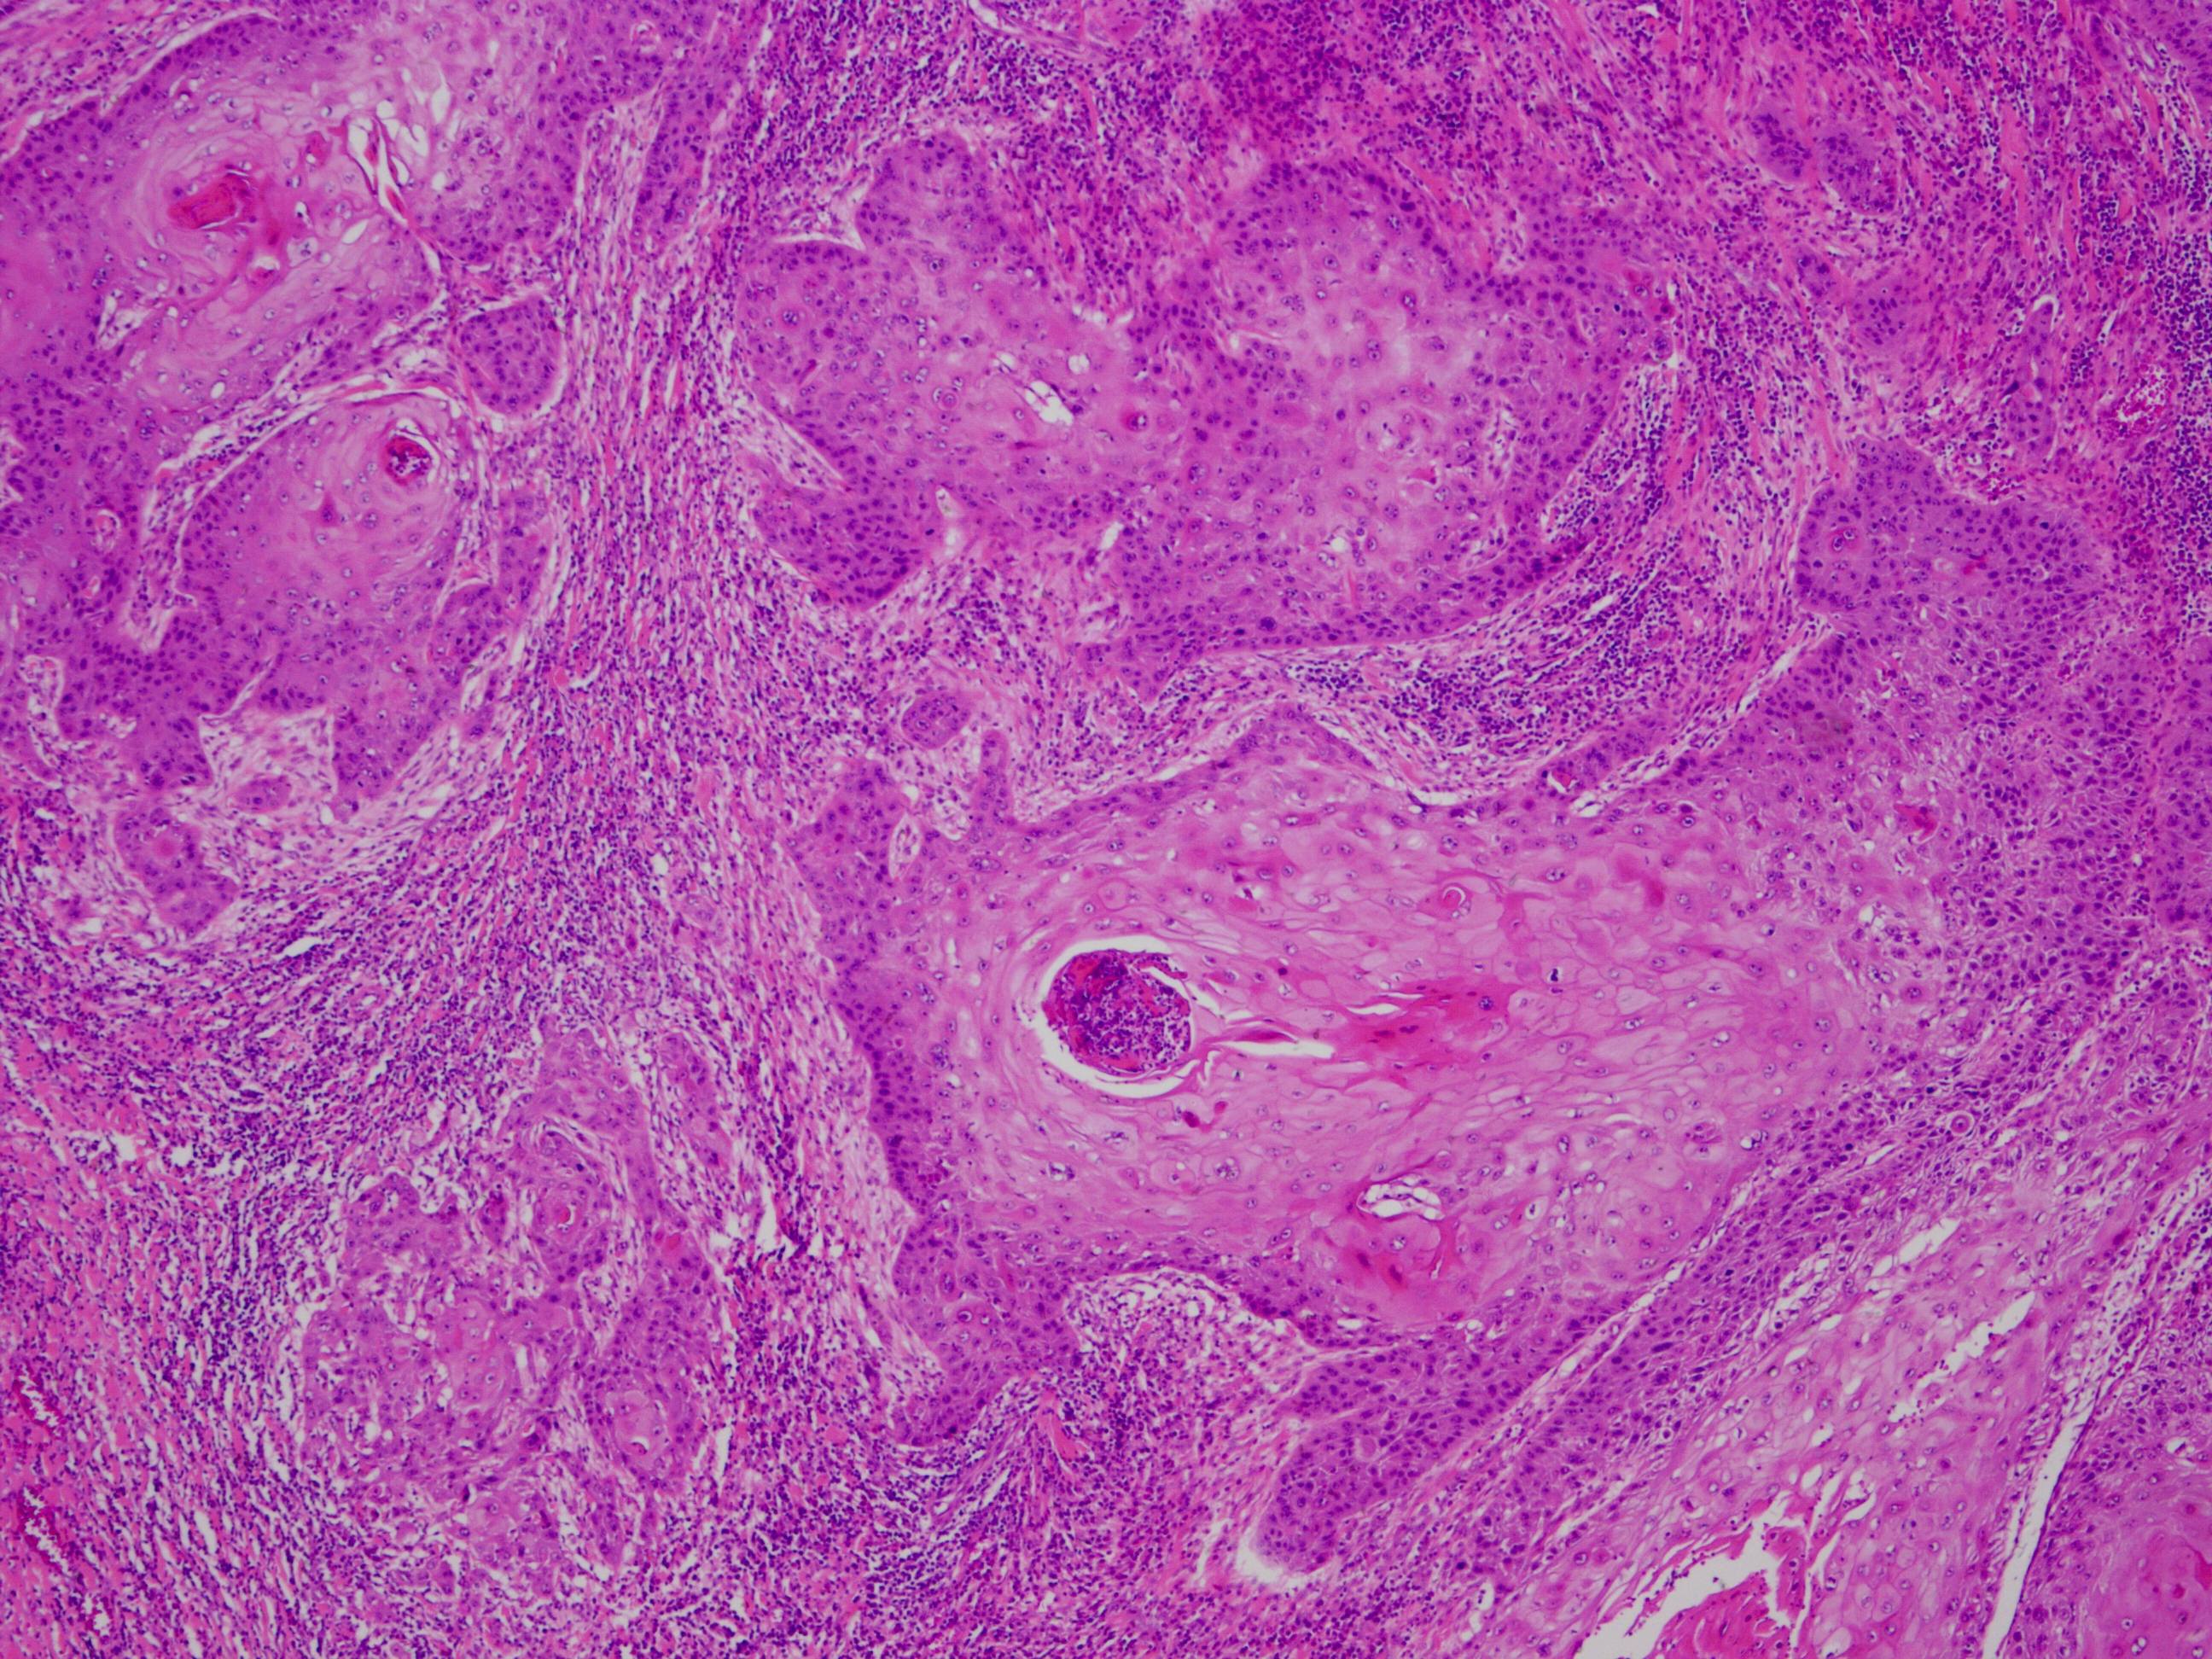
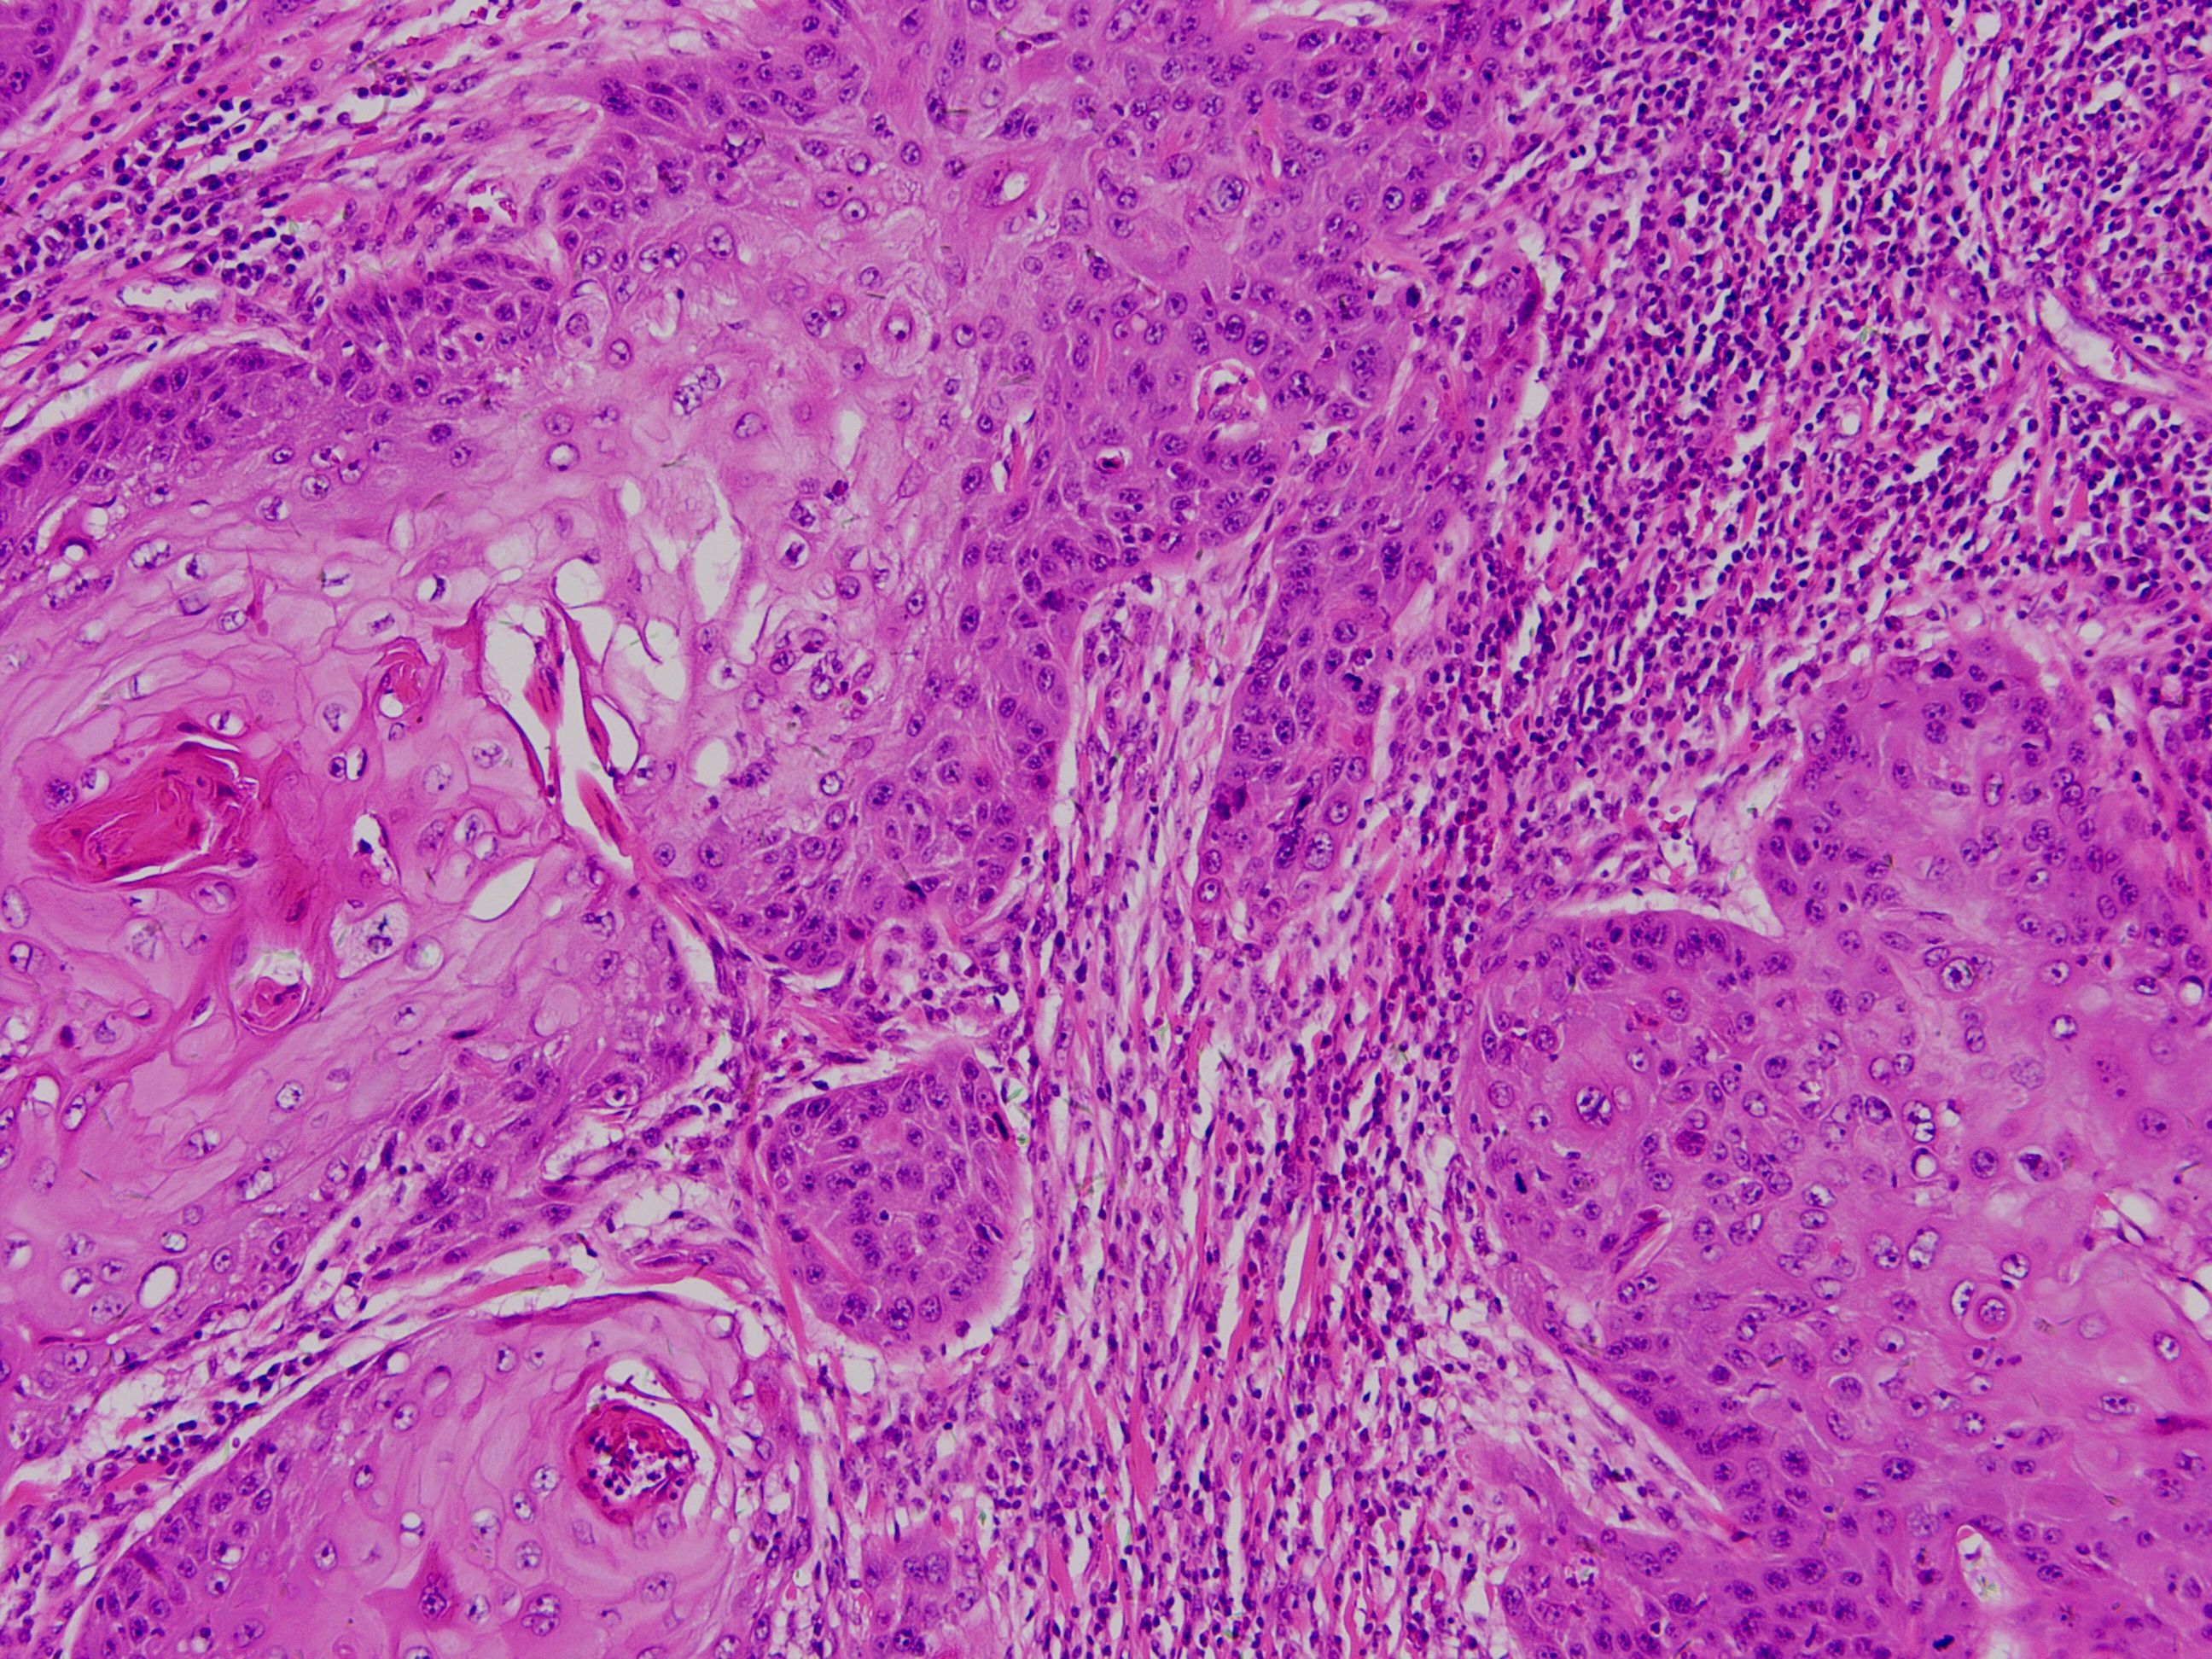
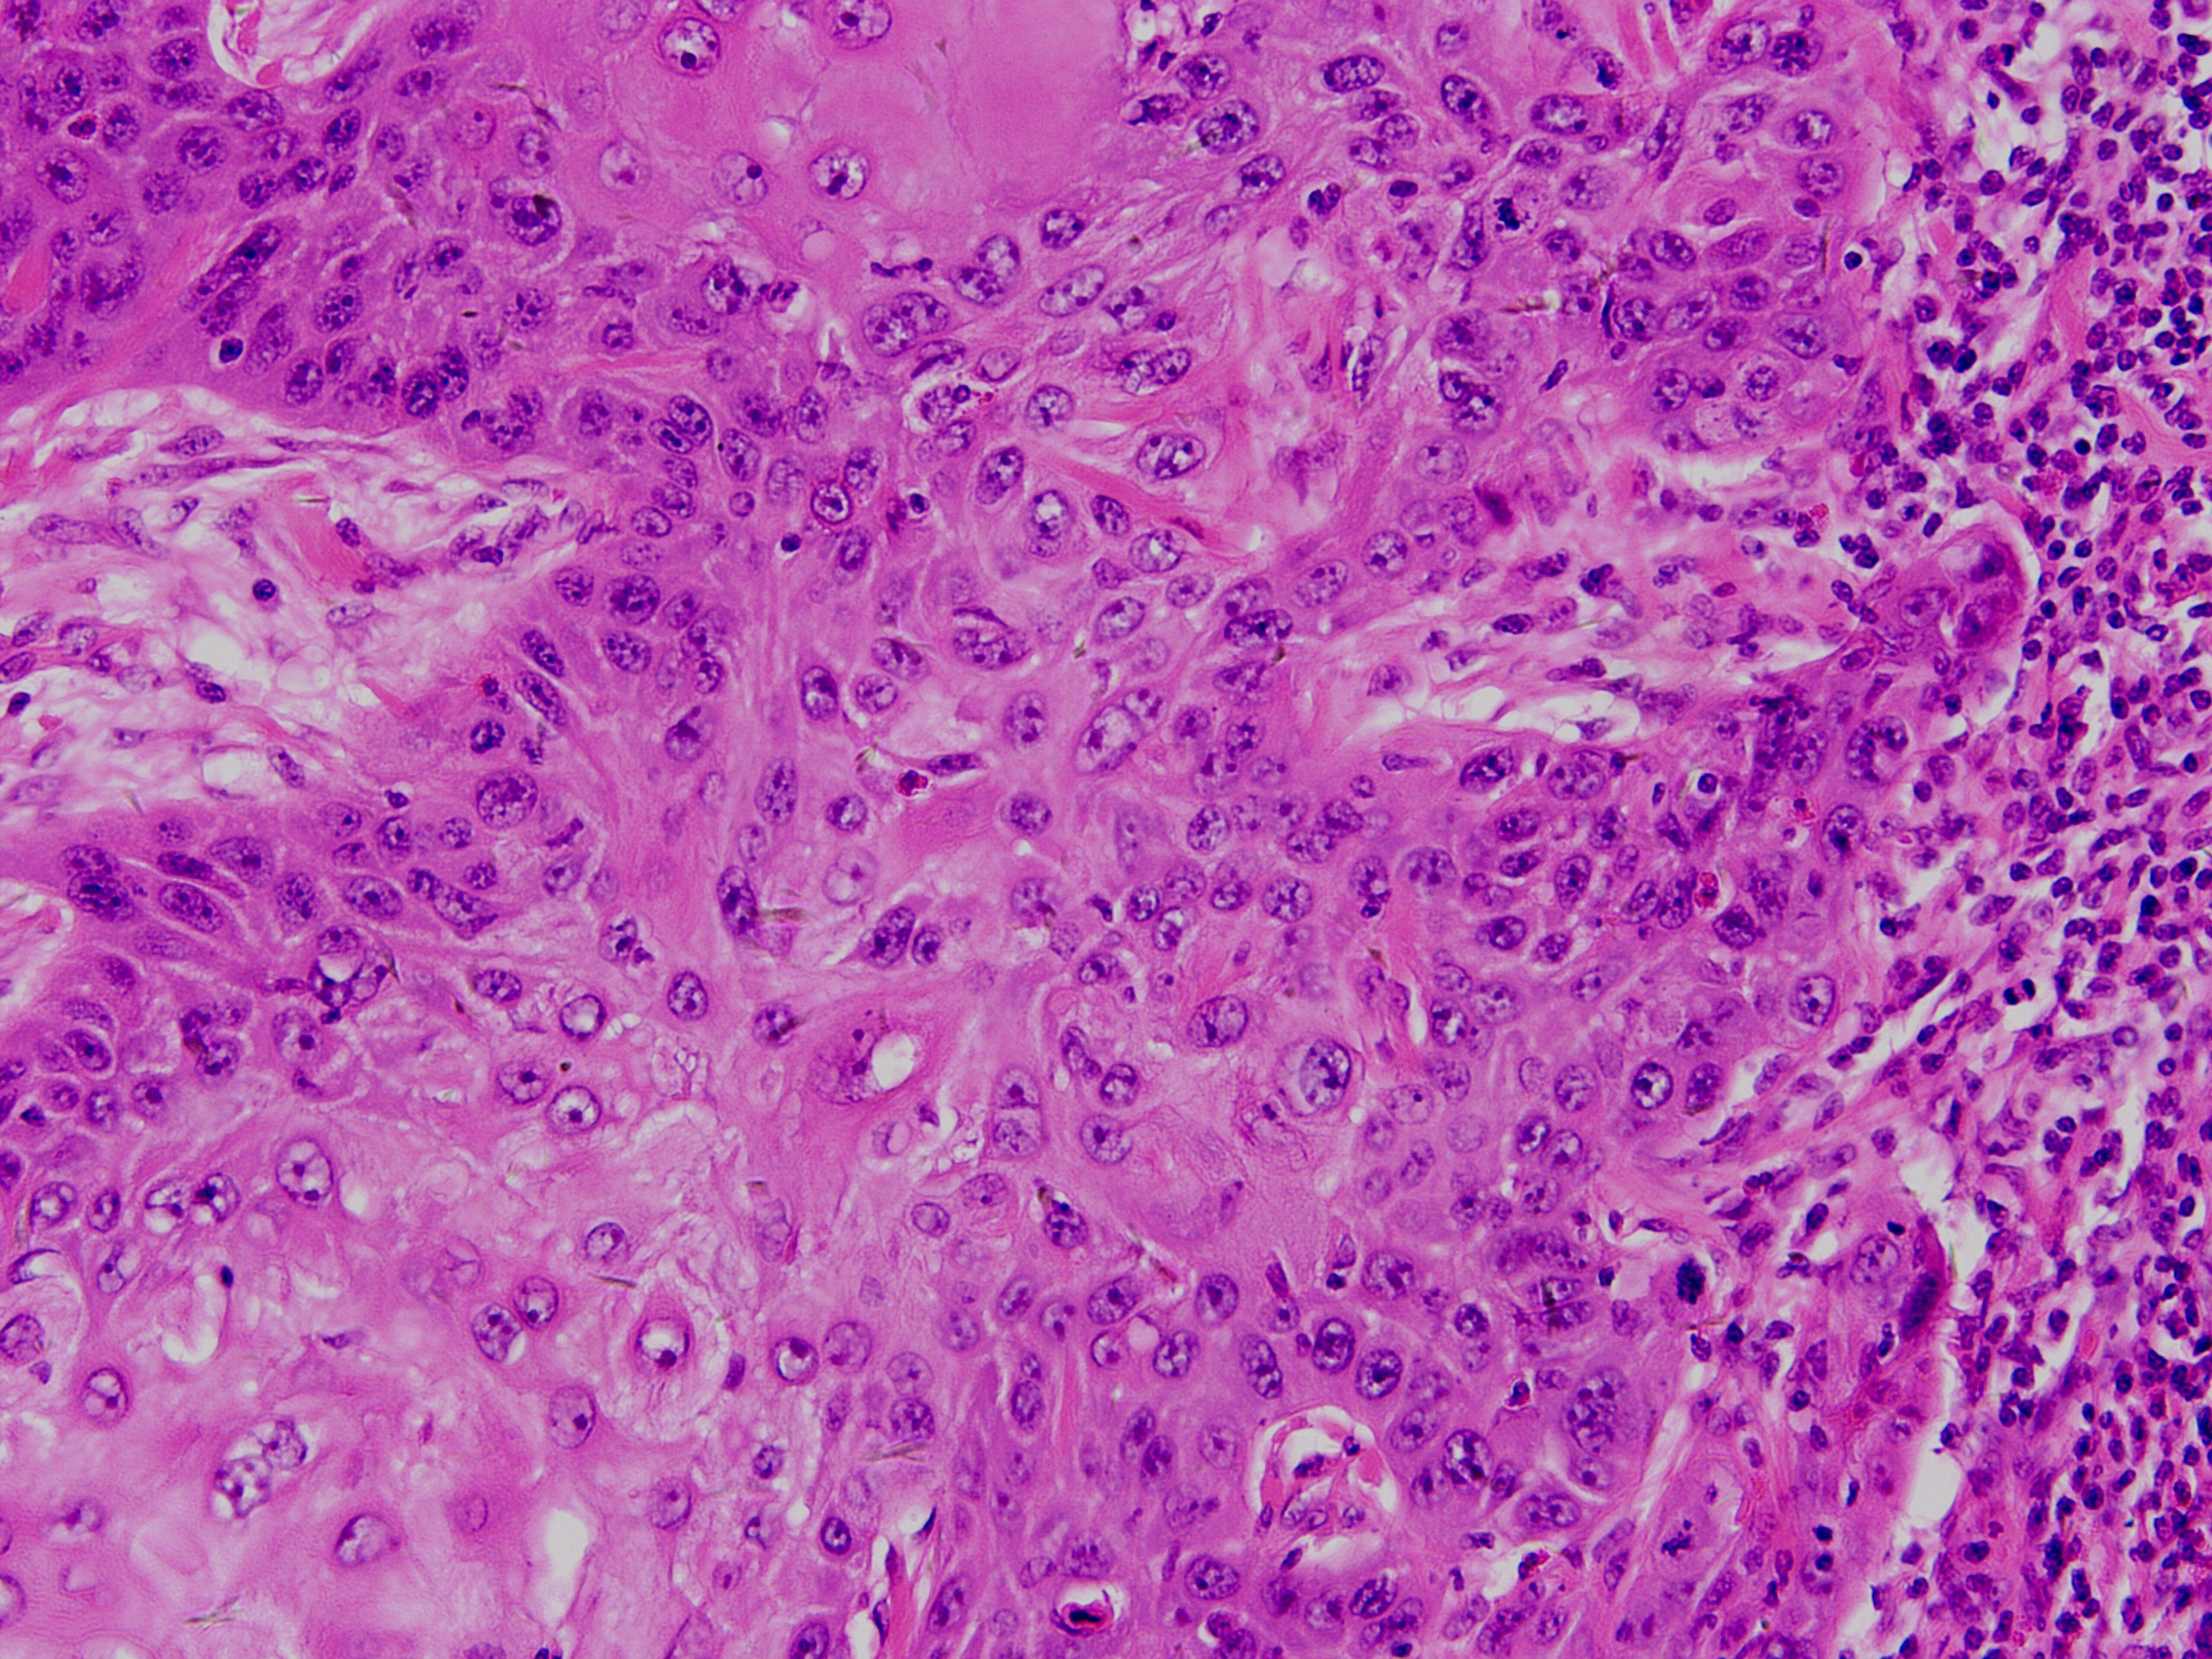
Paraffin section from the gingiva or jaw, H&E: three views of one area from the central part of the tumor using 4x, 10x and 20x objectives, in that order.
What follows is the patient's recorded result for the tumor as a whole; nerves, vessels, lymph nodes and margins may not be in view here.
The recorded diagnosis is moderately differentiated squamous cell carcinoma of the gingiva or jaw. The record shows no vascular invasion, perineural invasion or metastasis to head and neck lymph nodes. The surgical margin was negative.